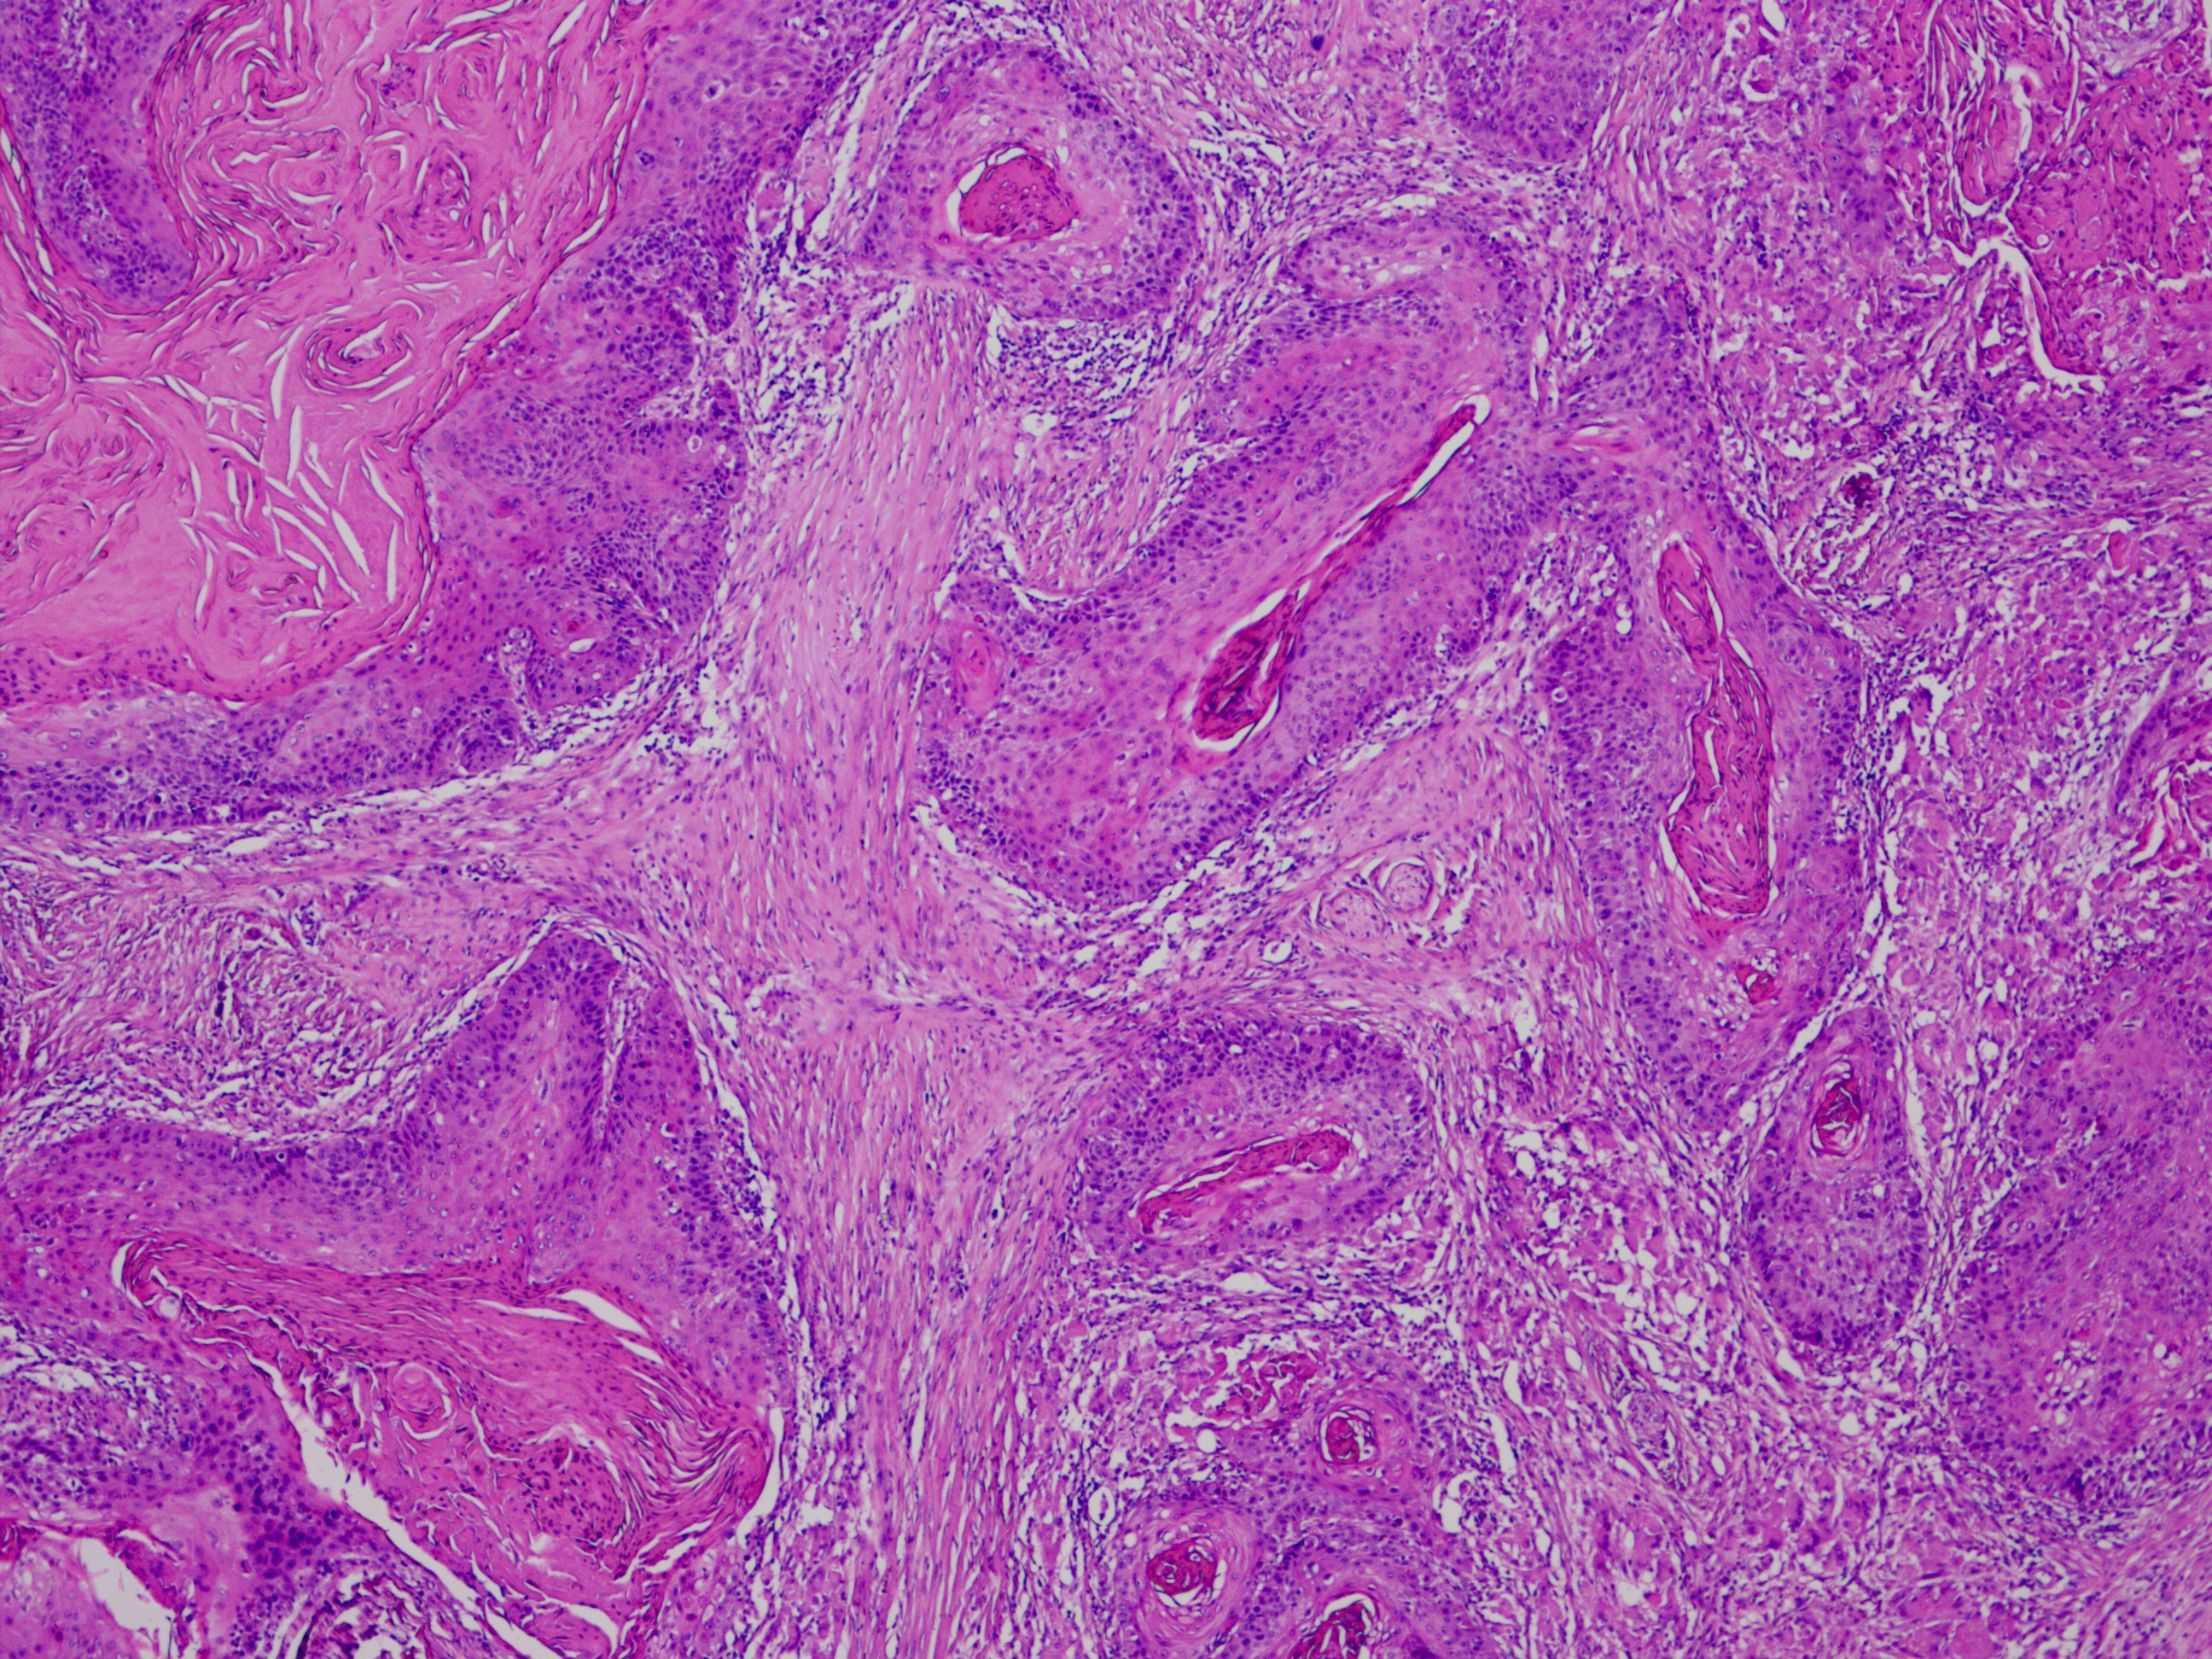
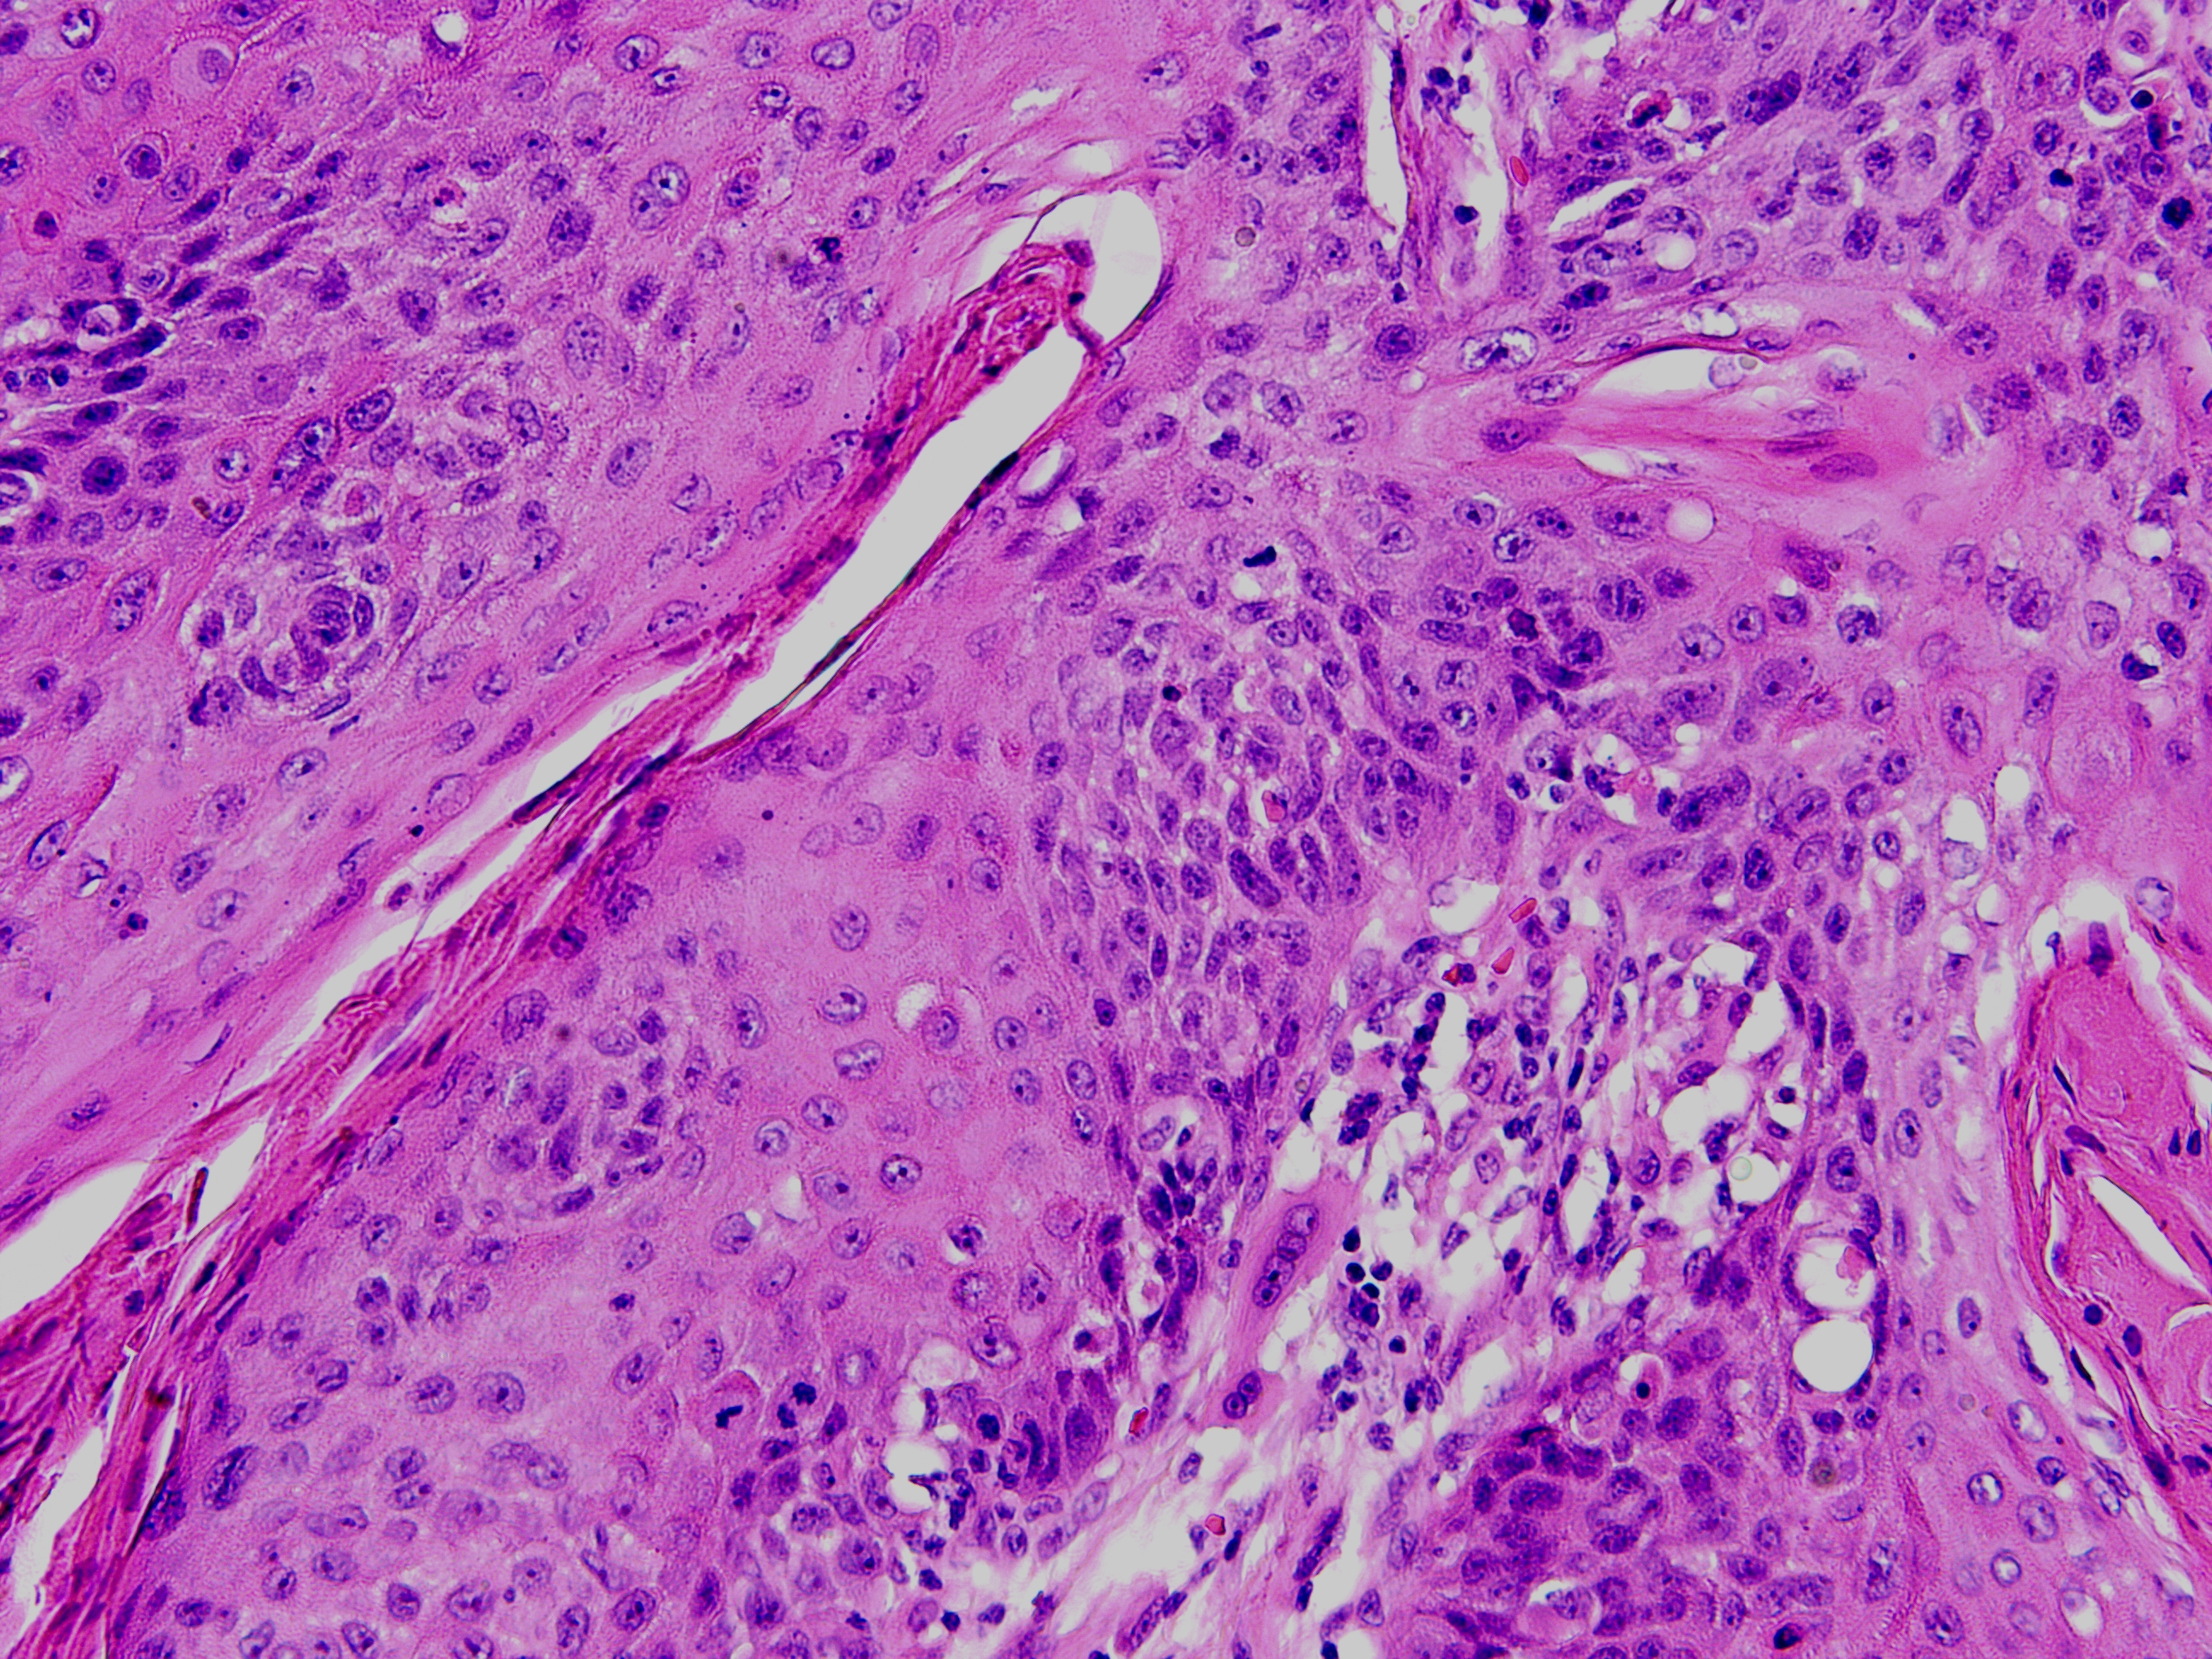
Light microscopy, hematoxylin and eosin stain, tissue from the tongue. In view is the tumor core.
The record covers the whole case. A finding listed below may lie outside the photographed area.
{"diagnosis": "squamous cell carcinoma", "differentiation": "moderately differentiated", "recorded_in_chart": {"perineural_invasion": false, "vascular_invasion": false, "lymph_node_metastasis": false, "resection_margin": "clear of tumor"}}